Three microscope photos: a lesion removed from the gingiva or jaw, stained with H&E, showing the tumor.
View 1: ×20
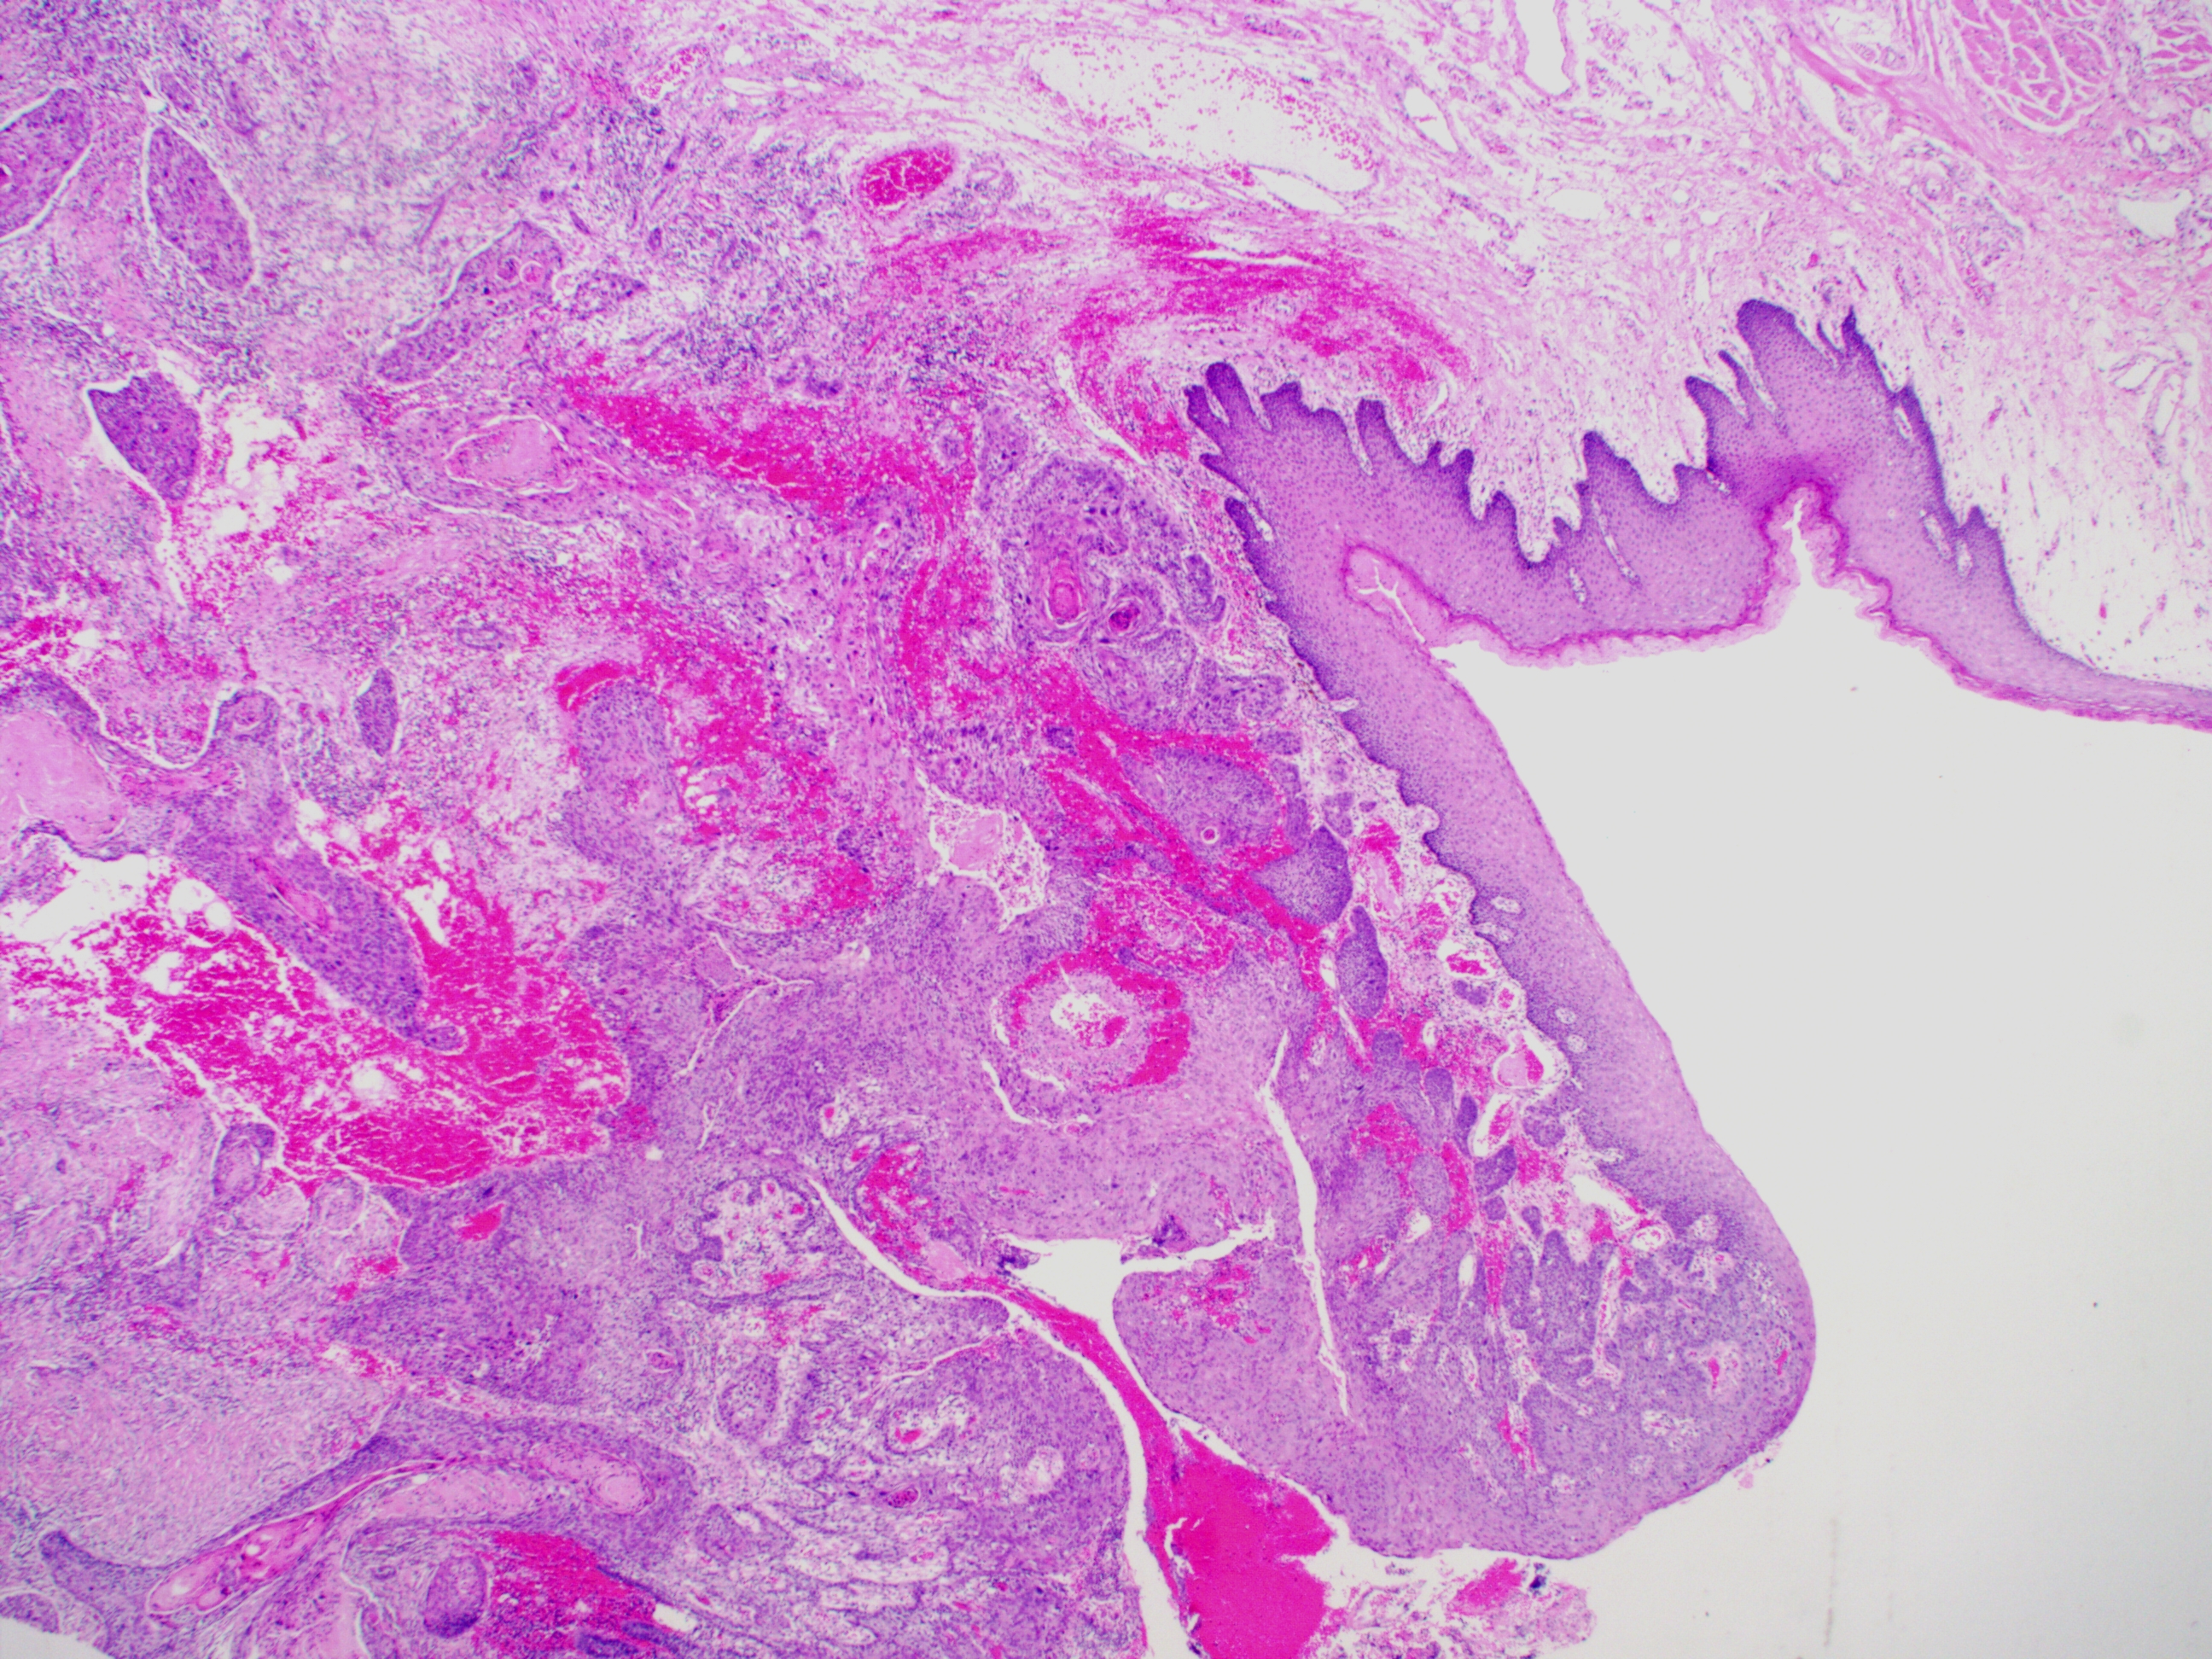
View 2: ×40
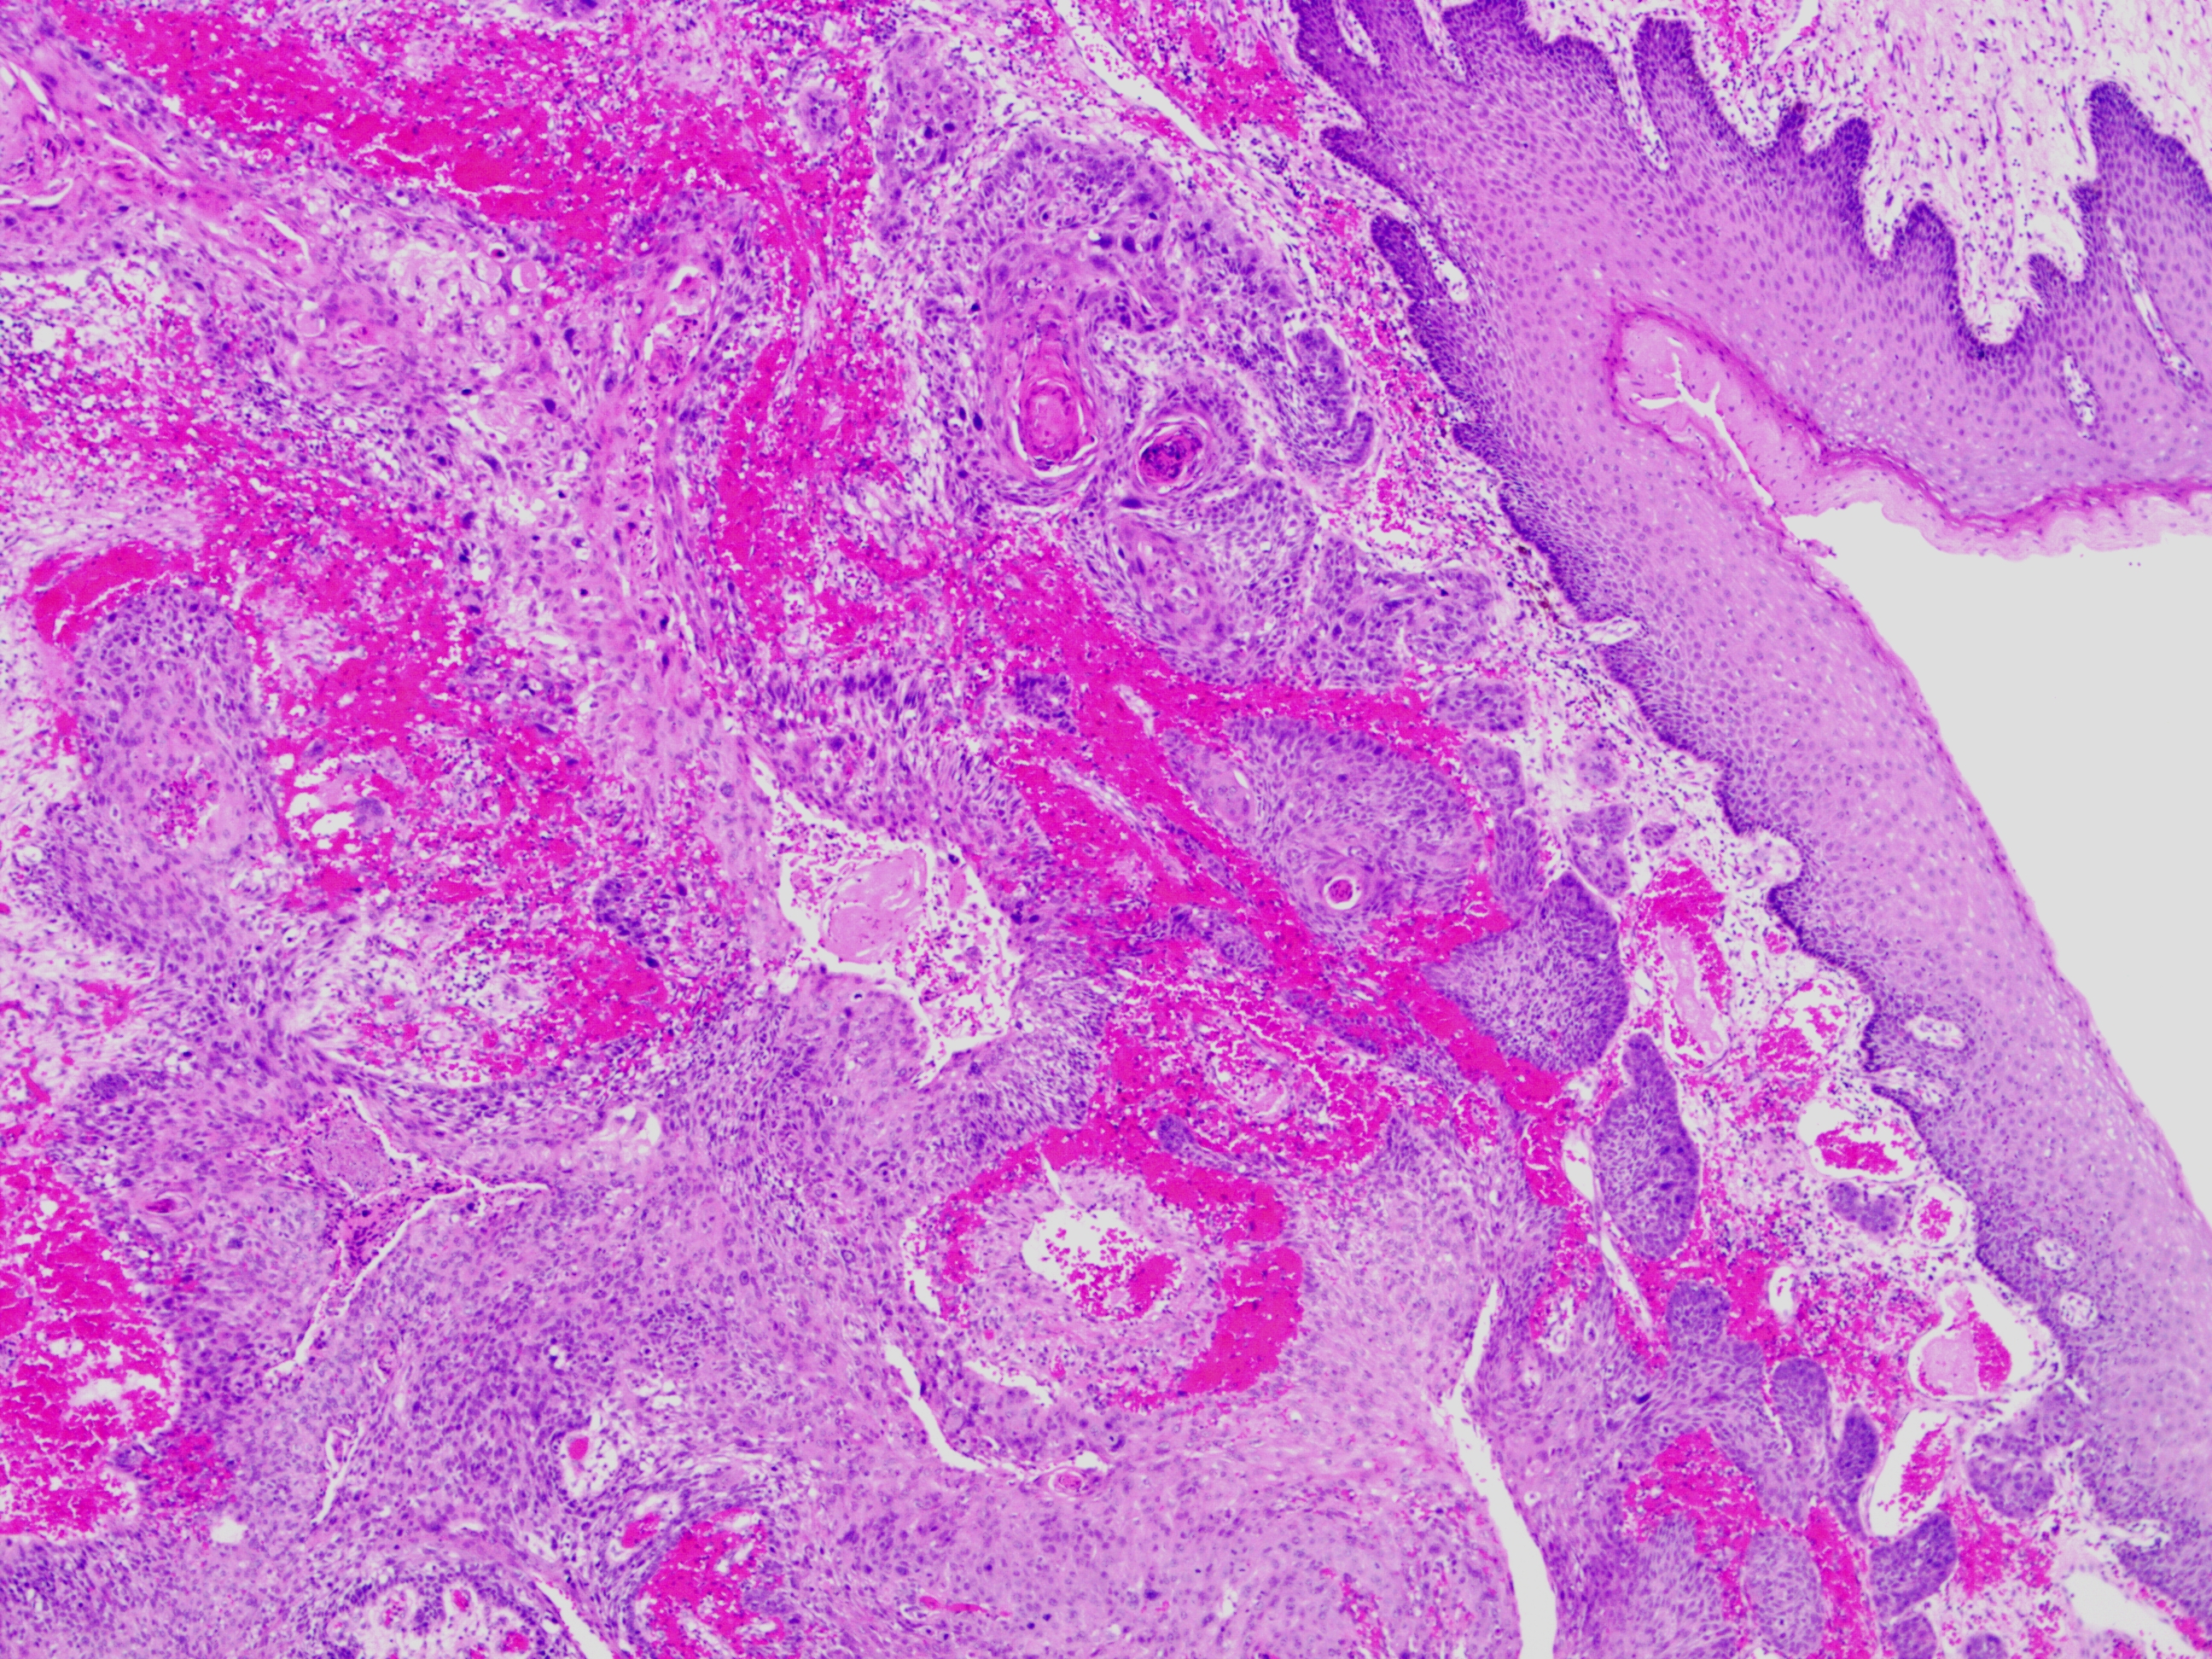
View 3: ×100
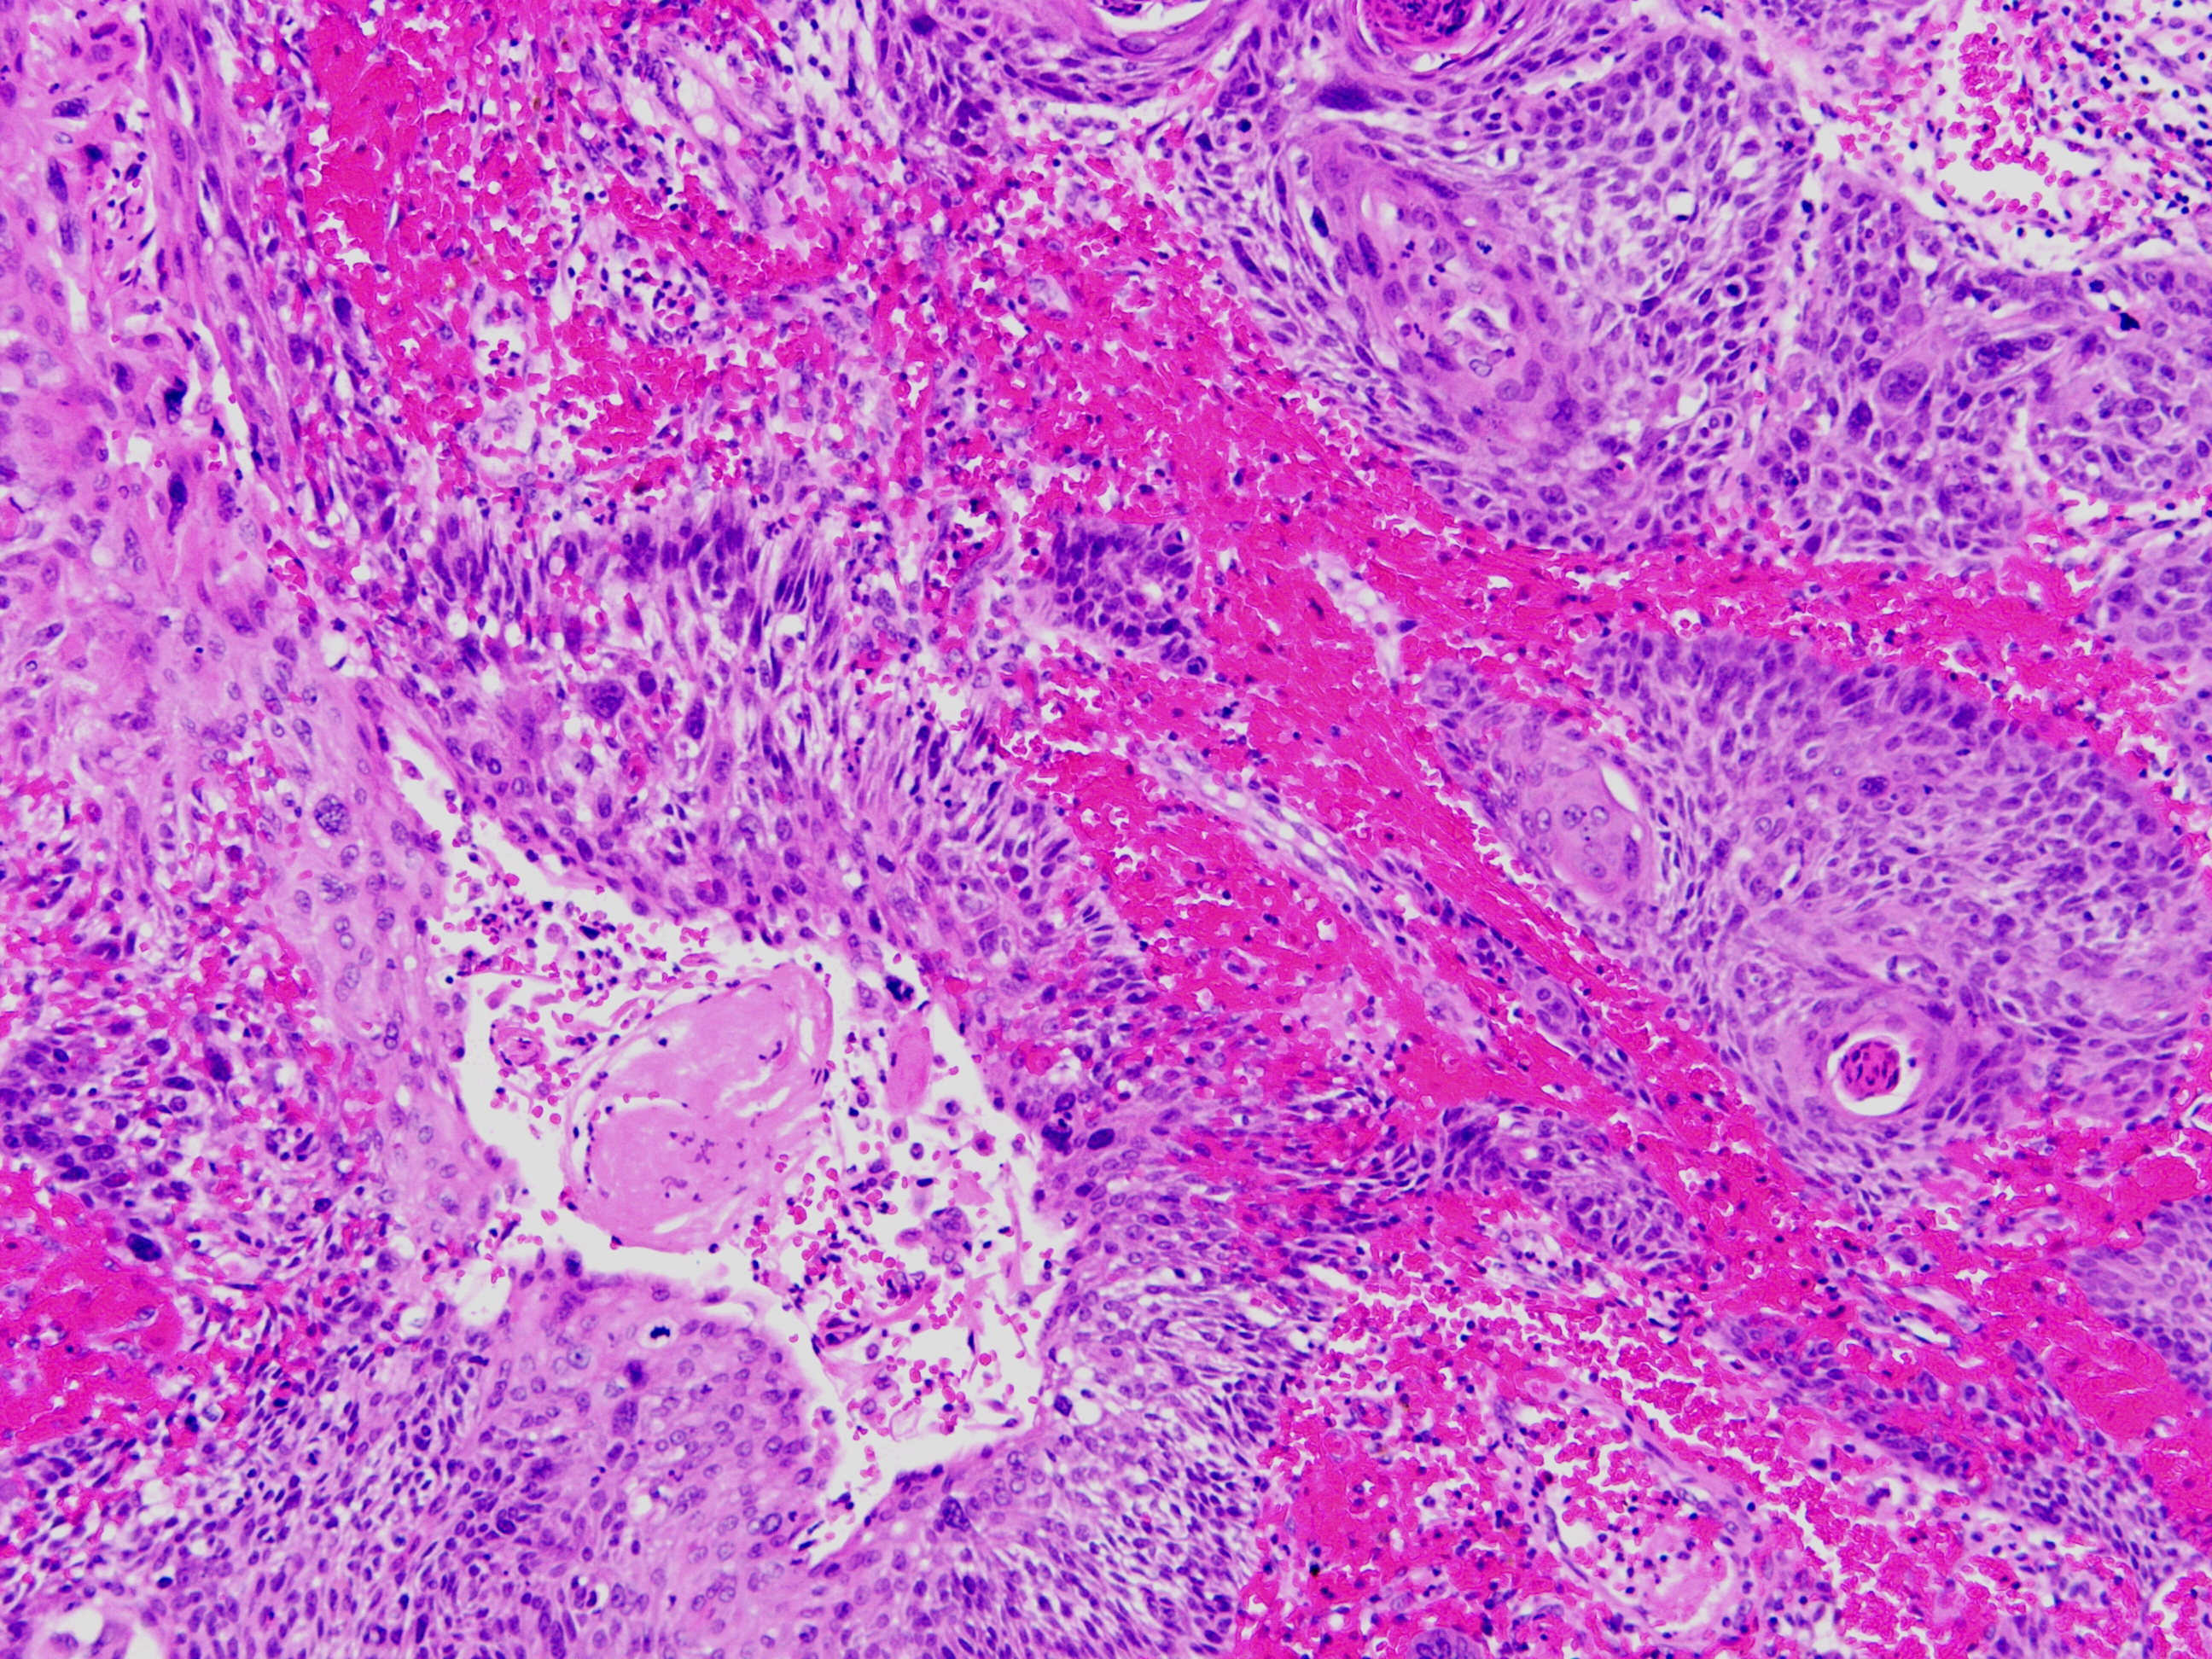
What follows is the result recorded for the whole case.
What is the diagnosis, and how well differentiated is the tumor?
Moderately differentiated squamous cell carcinoma (G2).